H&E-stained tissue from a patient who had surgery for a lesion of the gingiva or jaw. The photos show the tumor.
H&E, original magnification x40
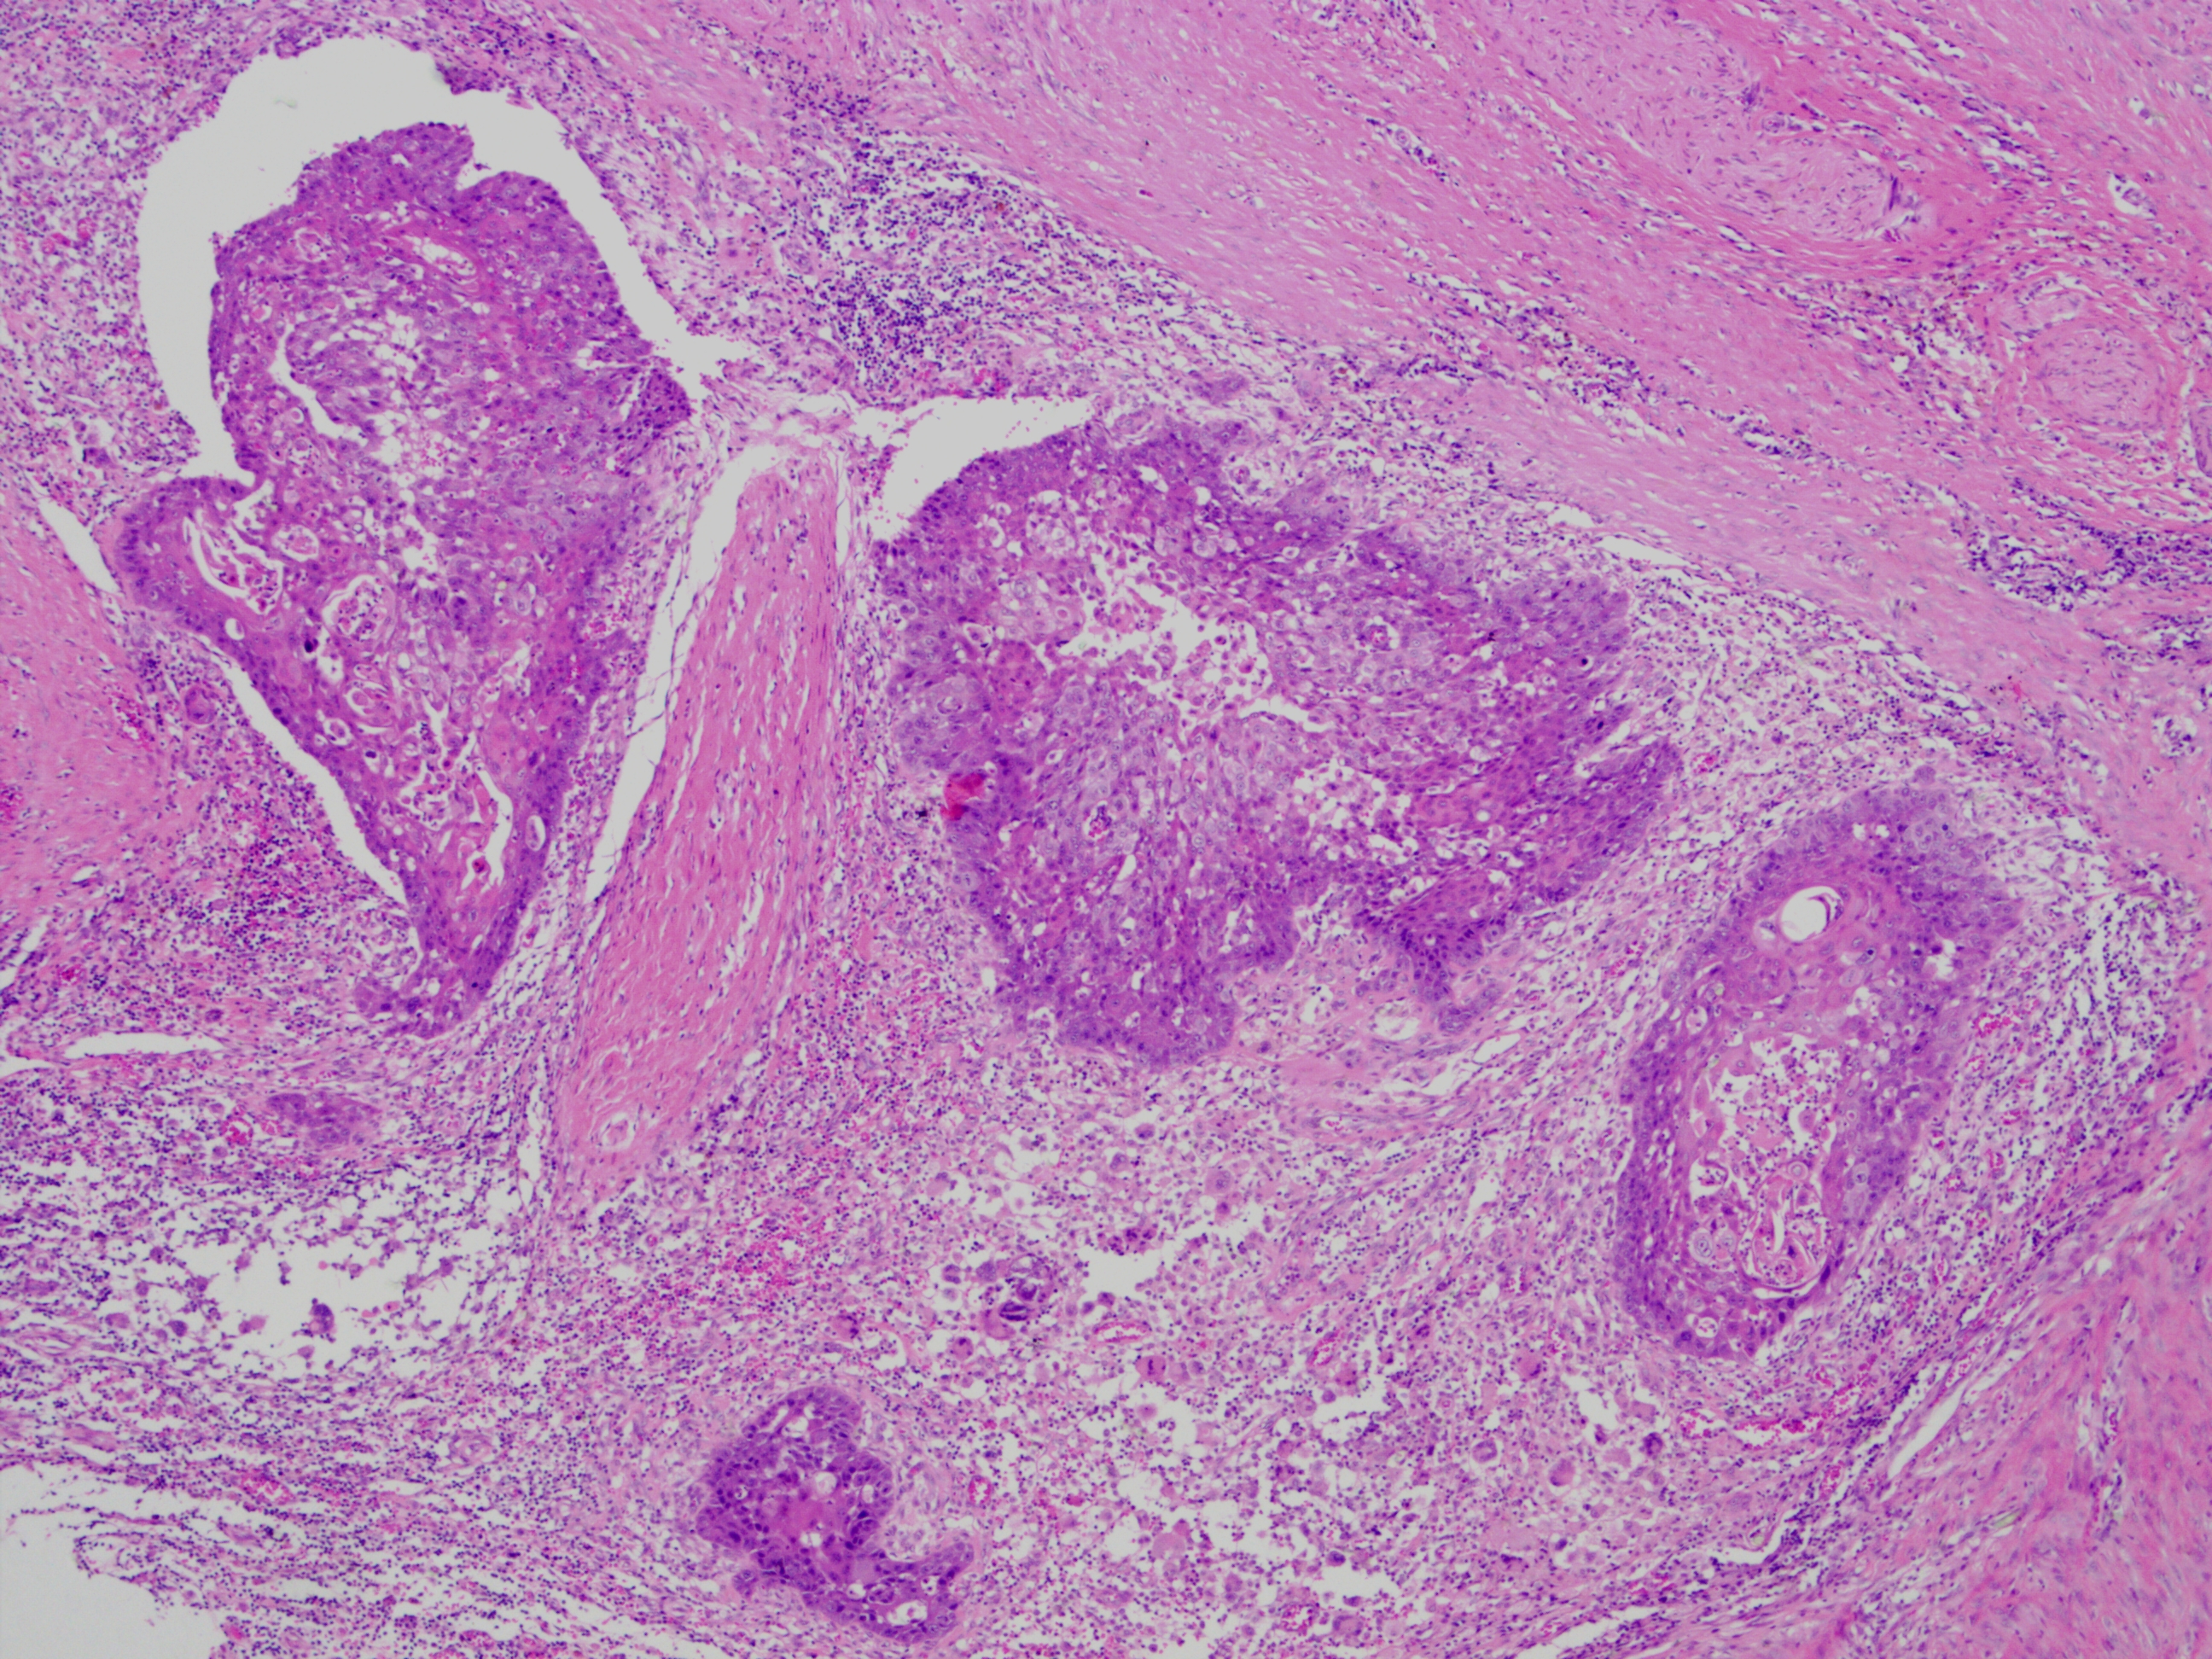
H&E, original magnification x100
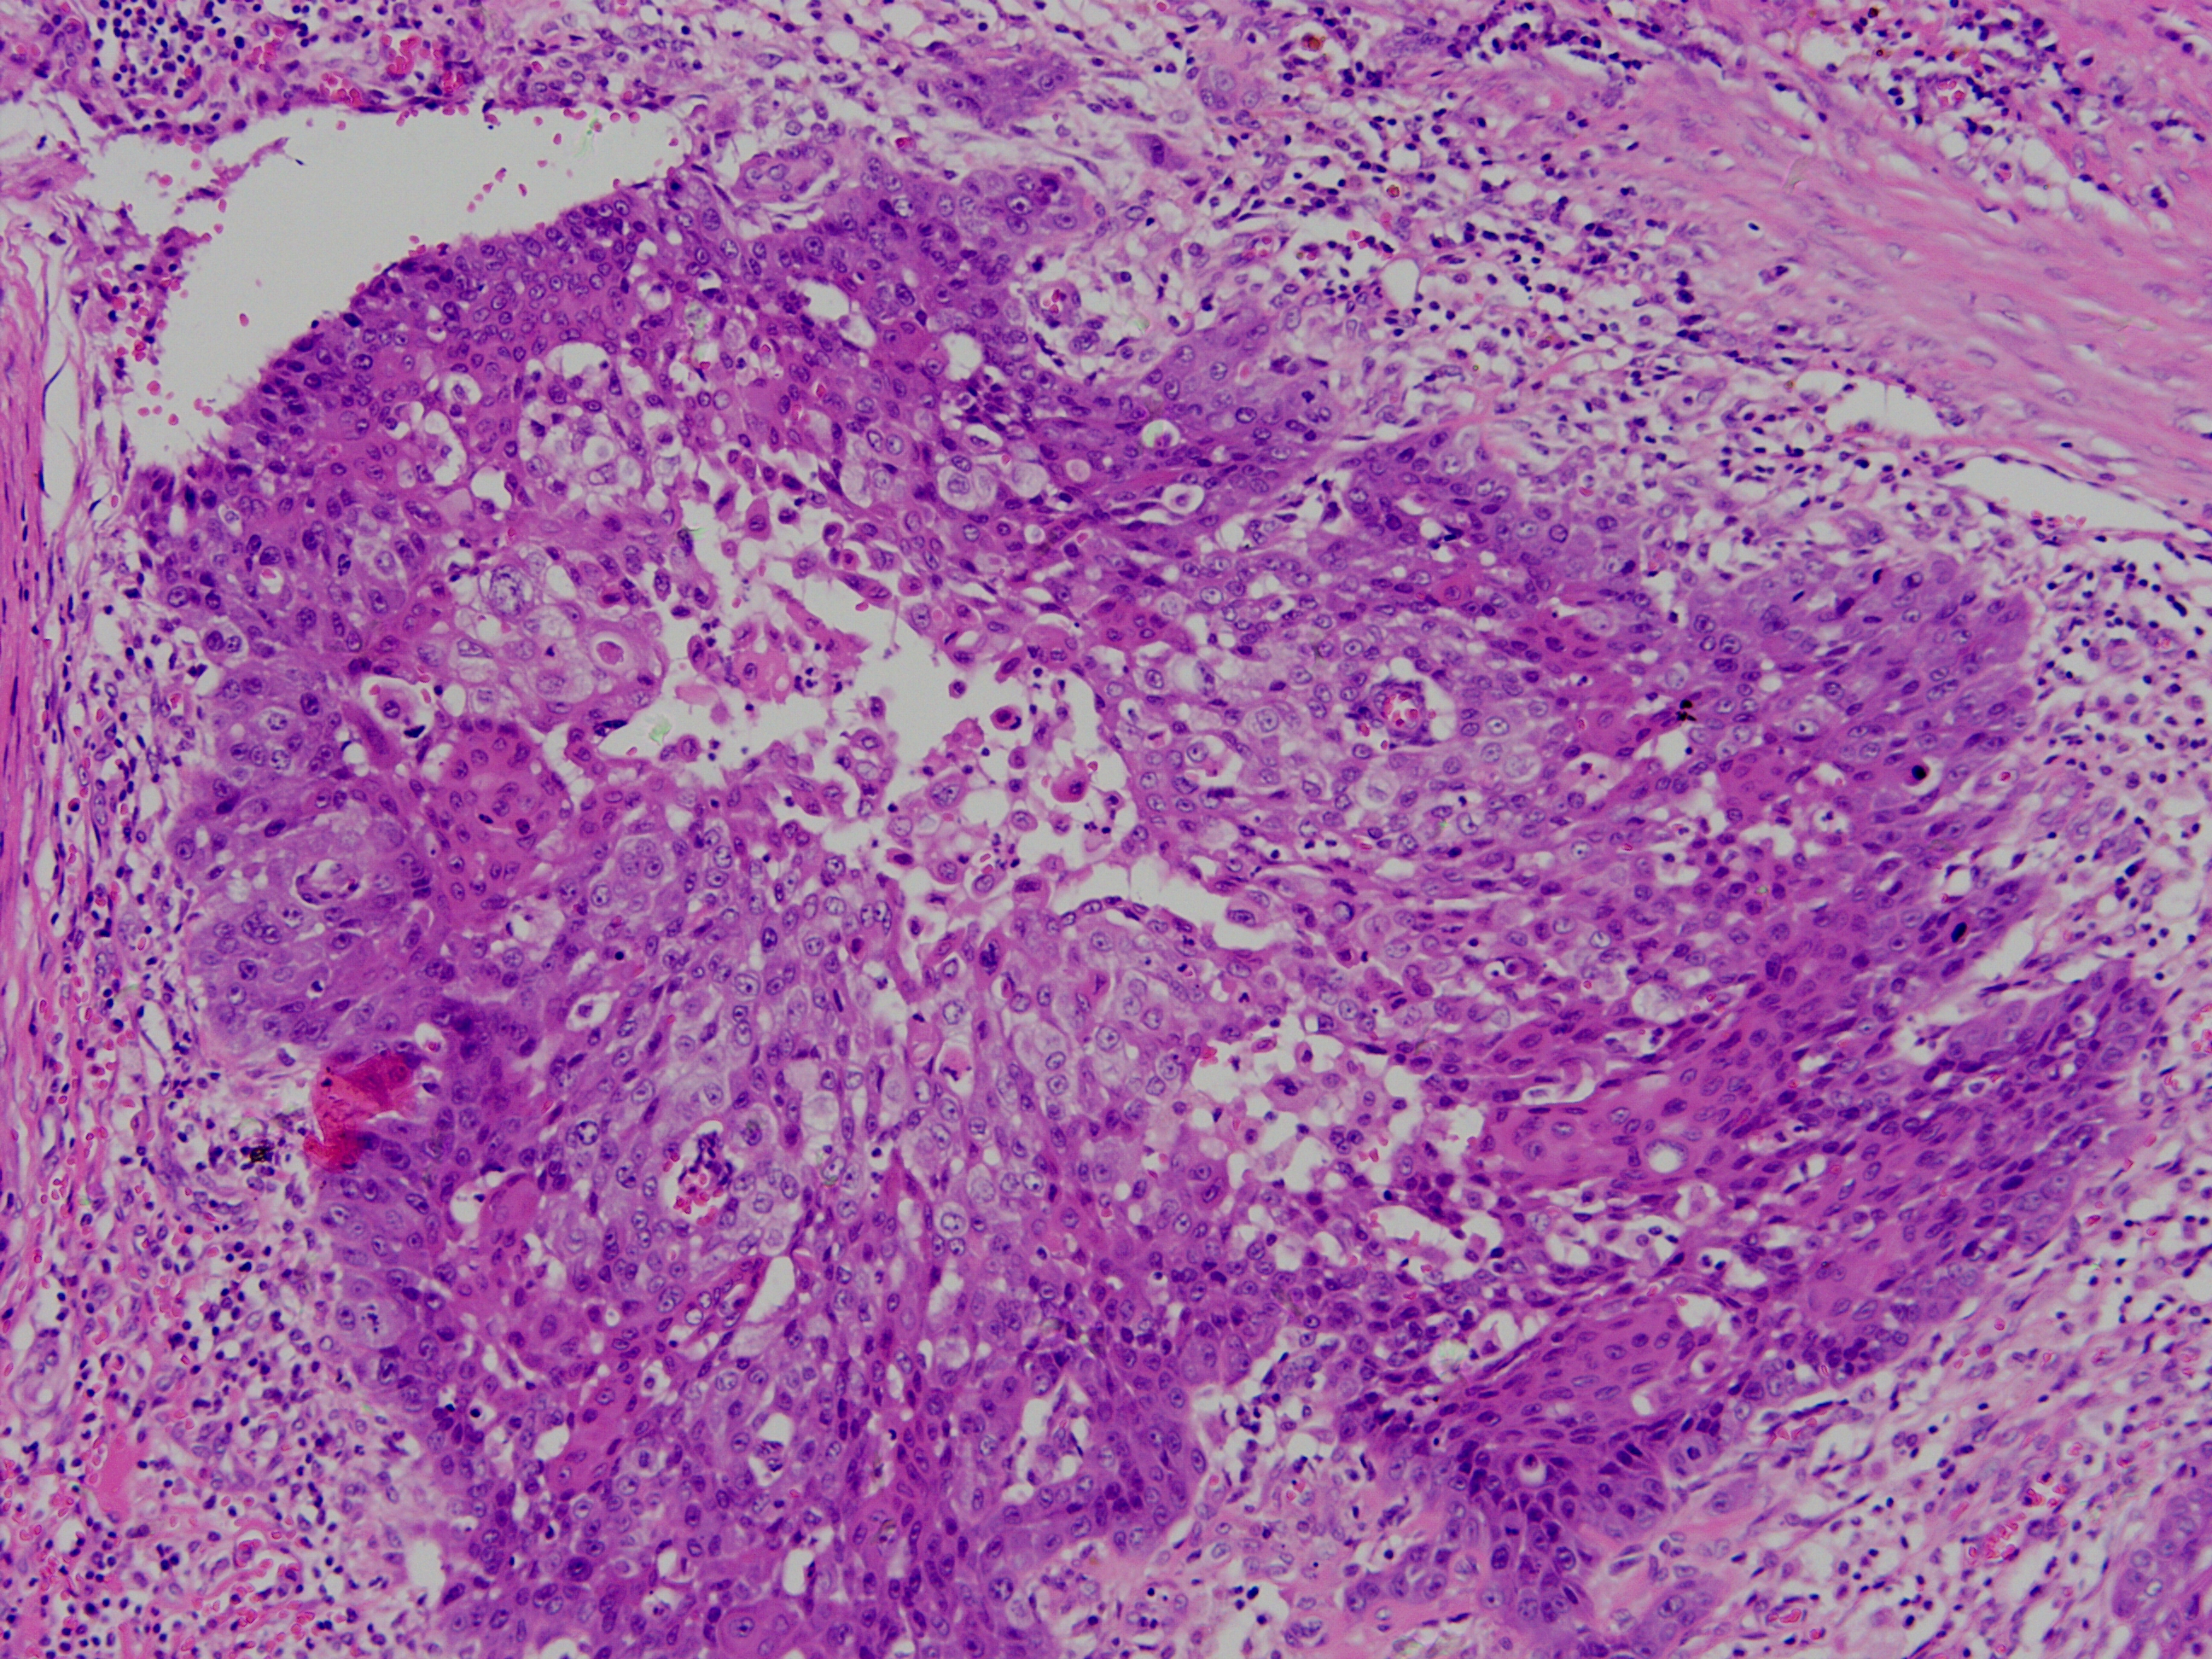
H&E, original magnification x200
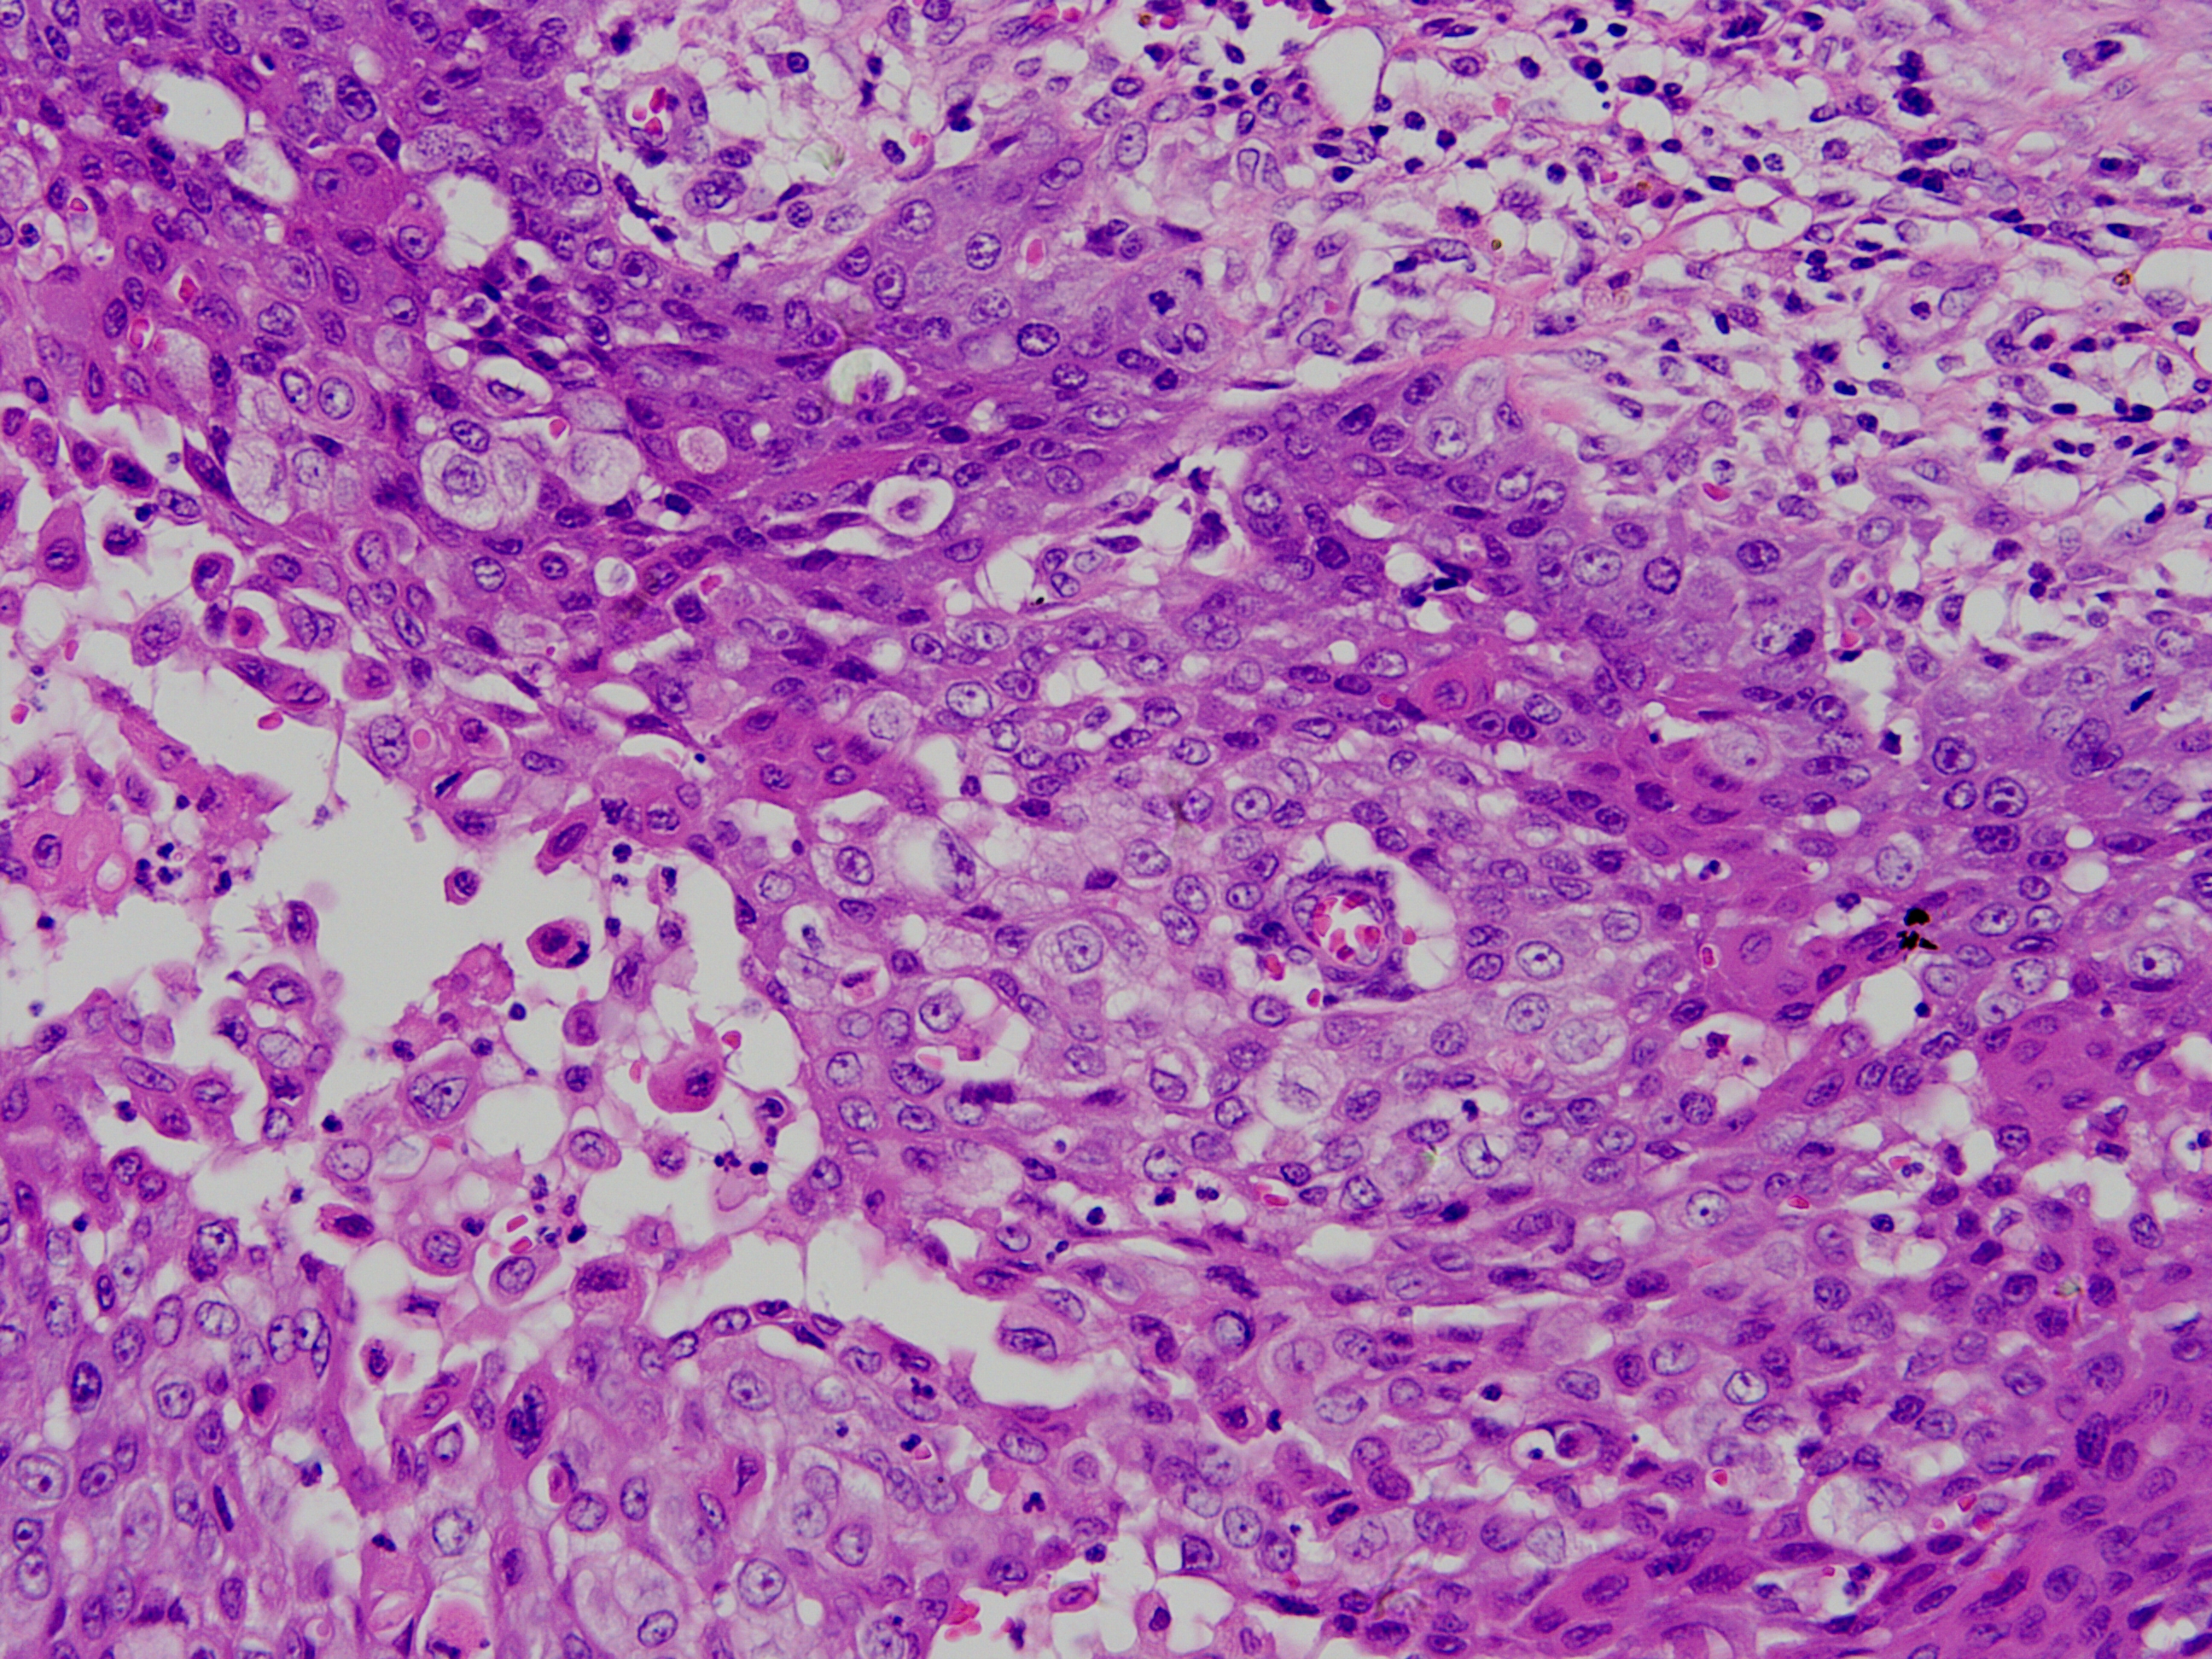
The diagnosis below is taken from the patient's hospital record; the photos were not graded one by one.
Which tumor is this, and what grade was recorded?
Oral squamous cell carcinoma, moderately differentiated.